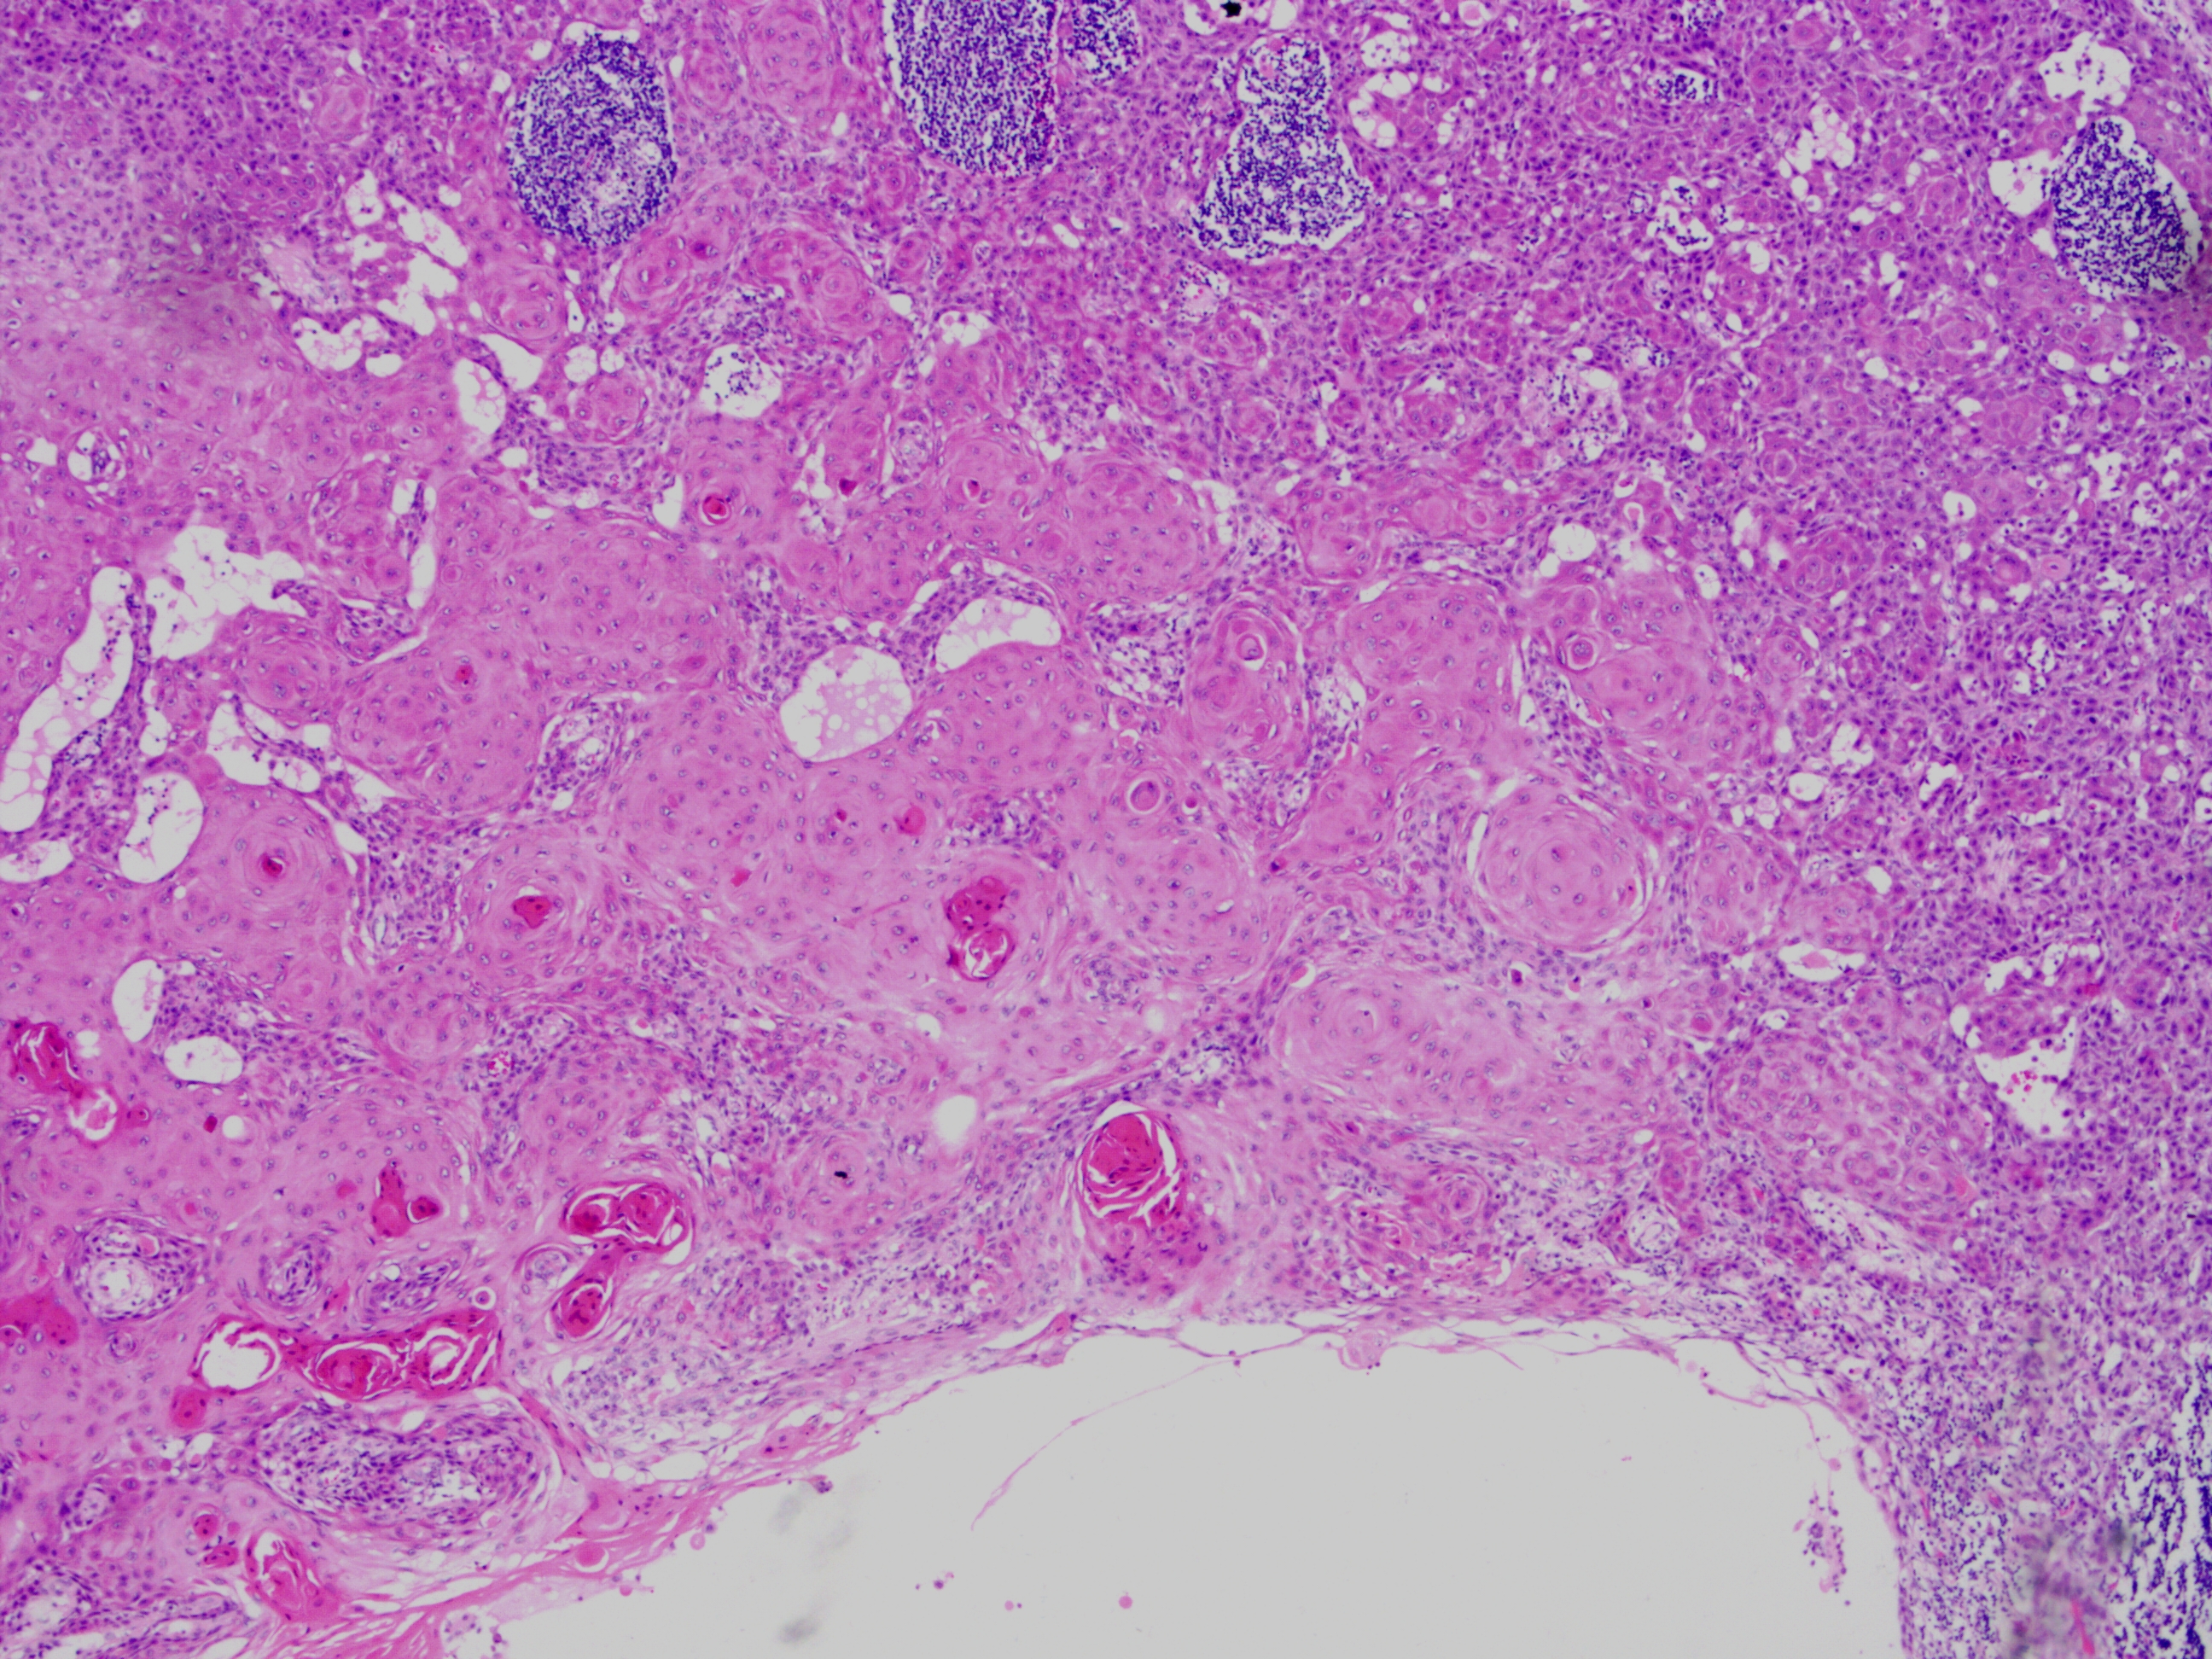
Above: total magnification 40×.
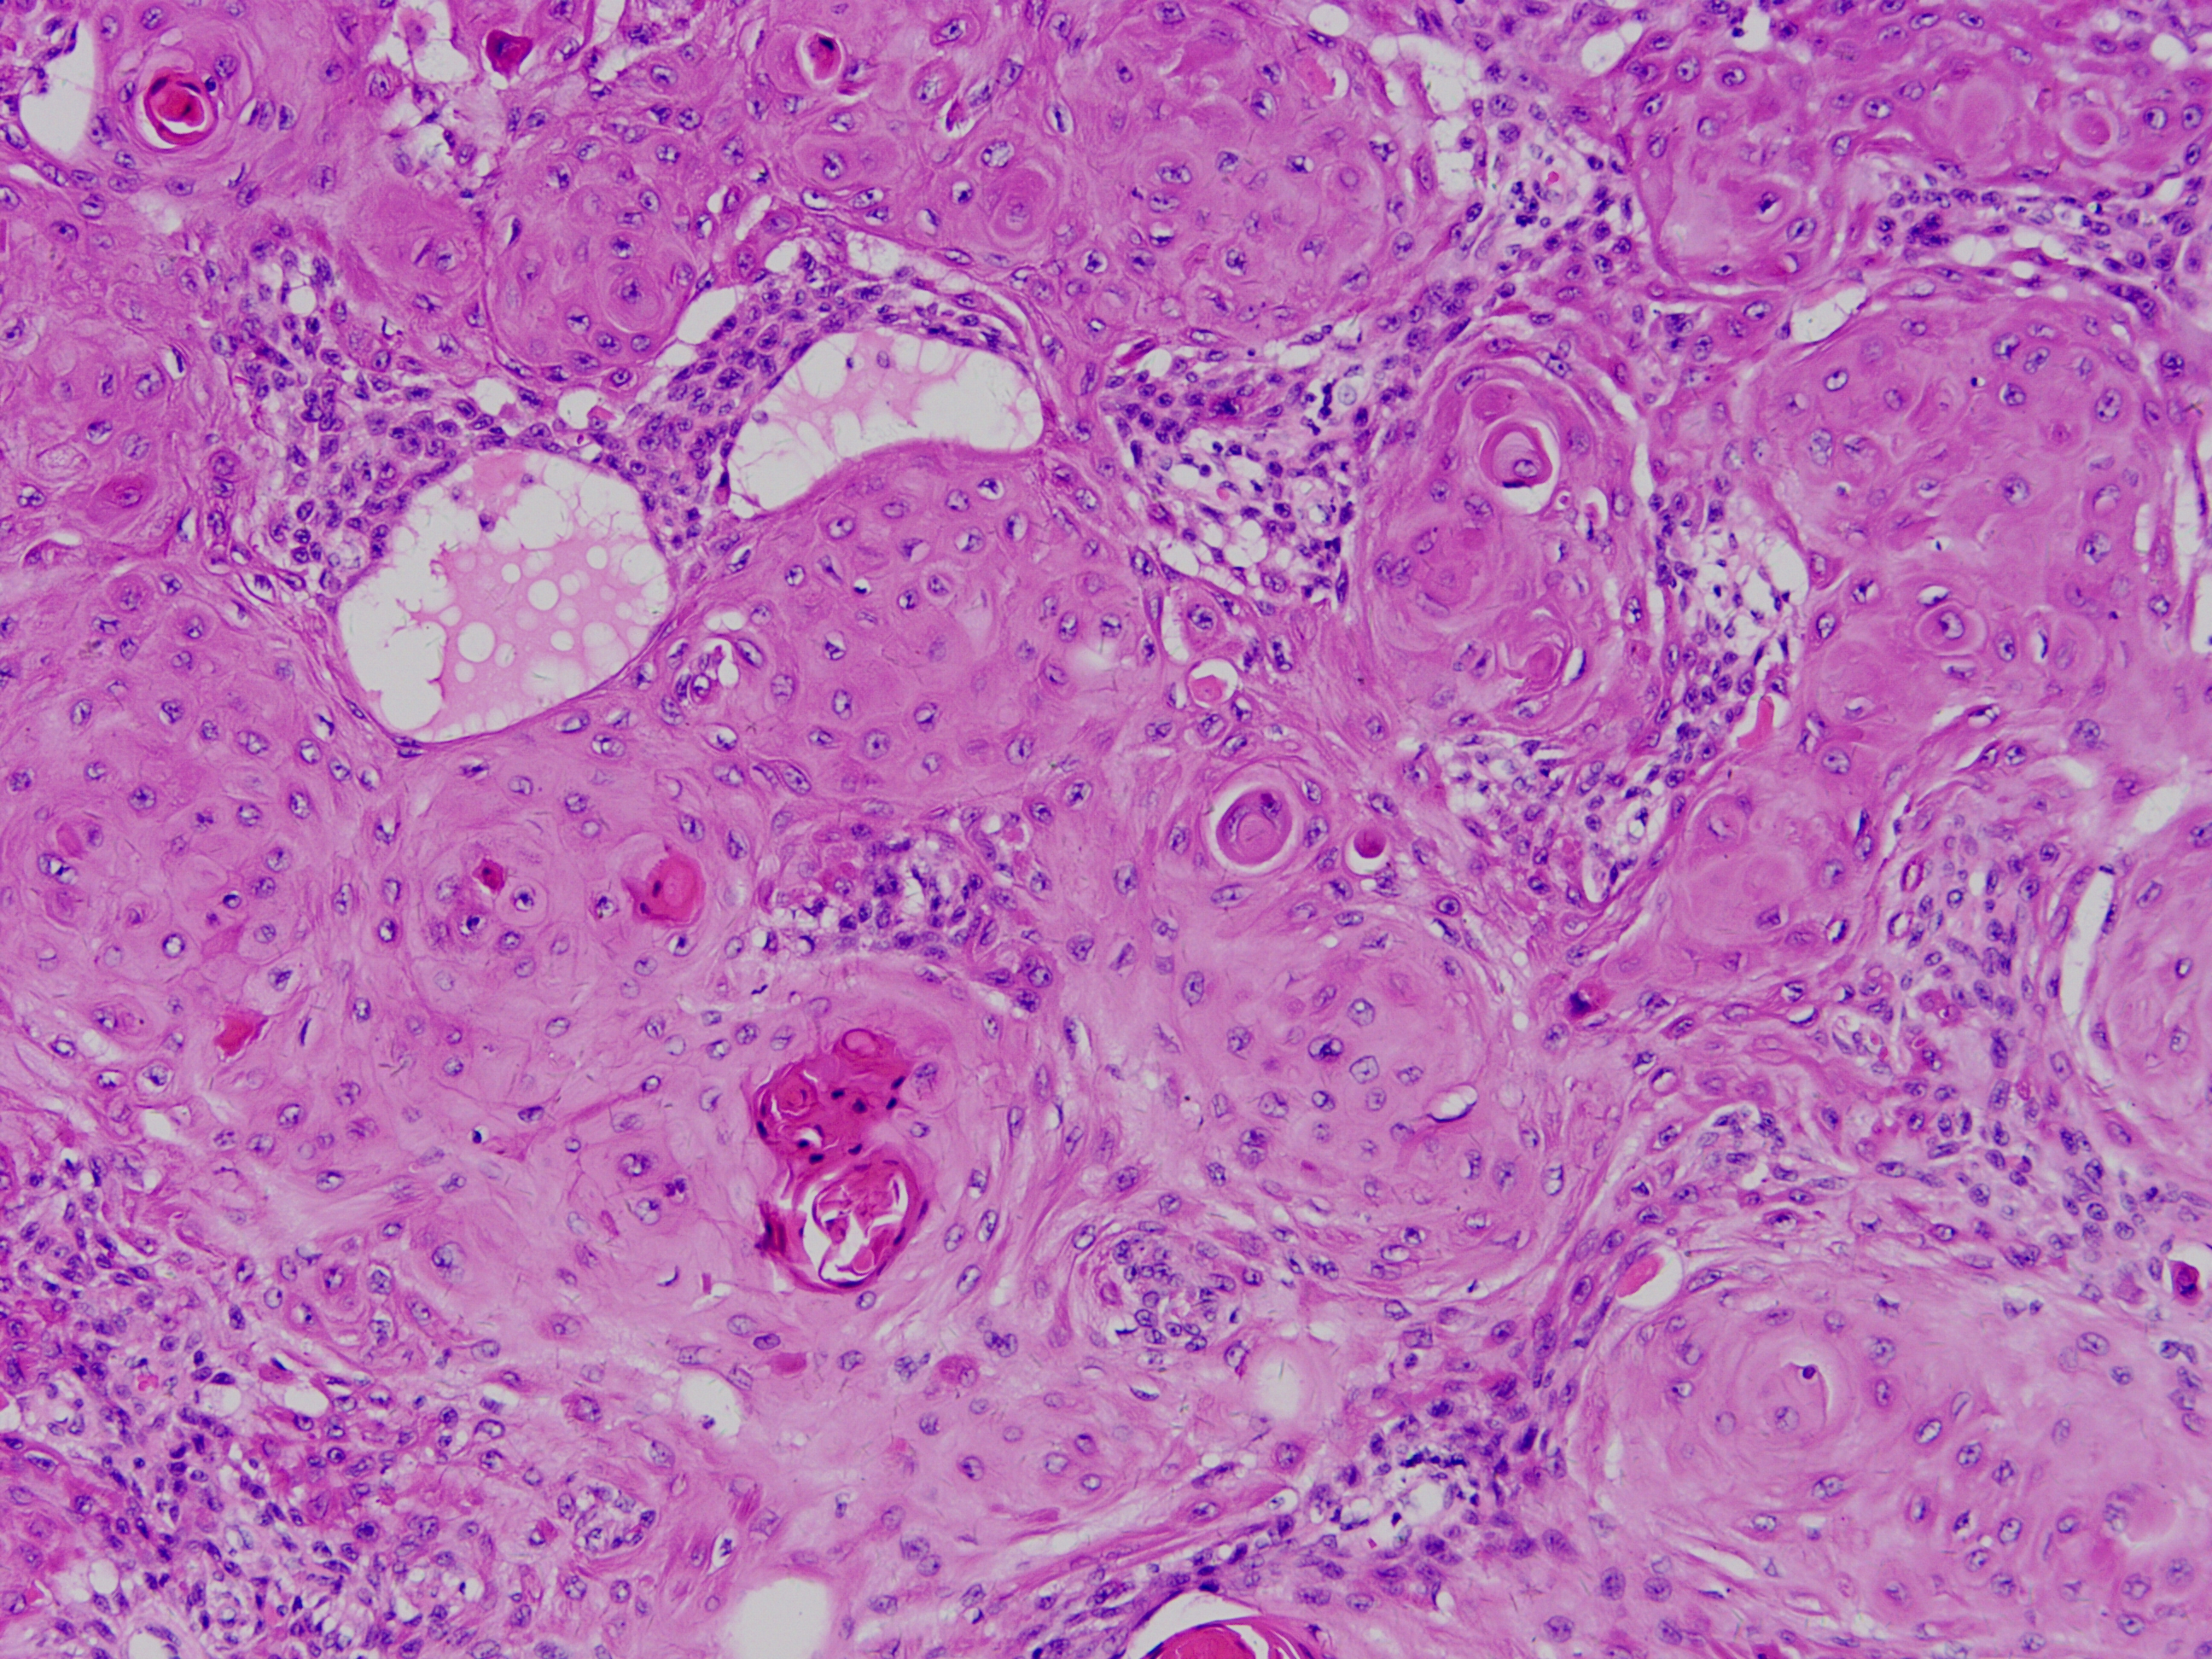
Above: total magnification 100×.
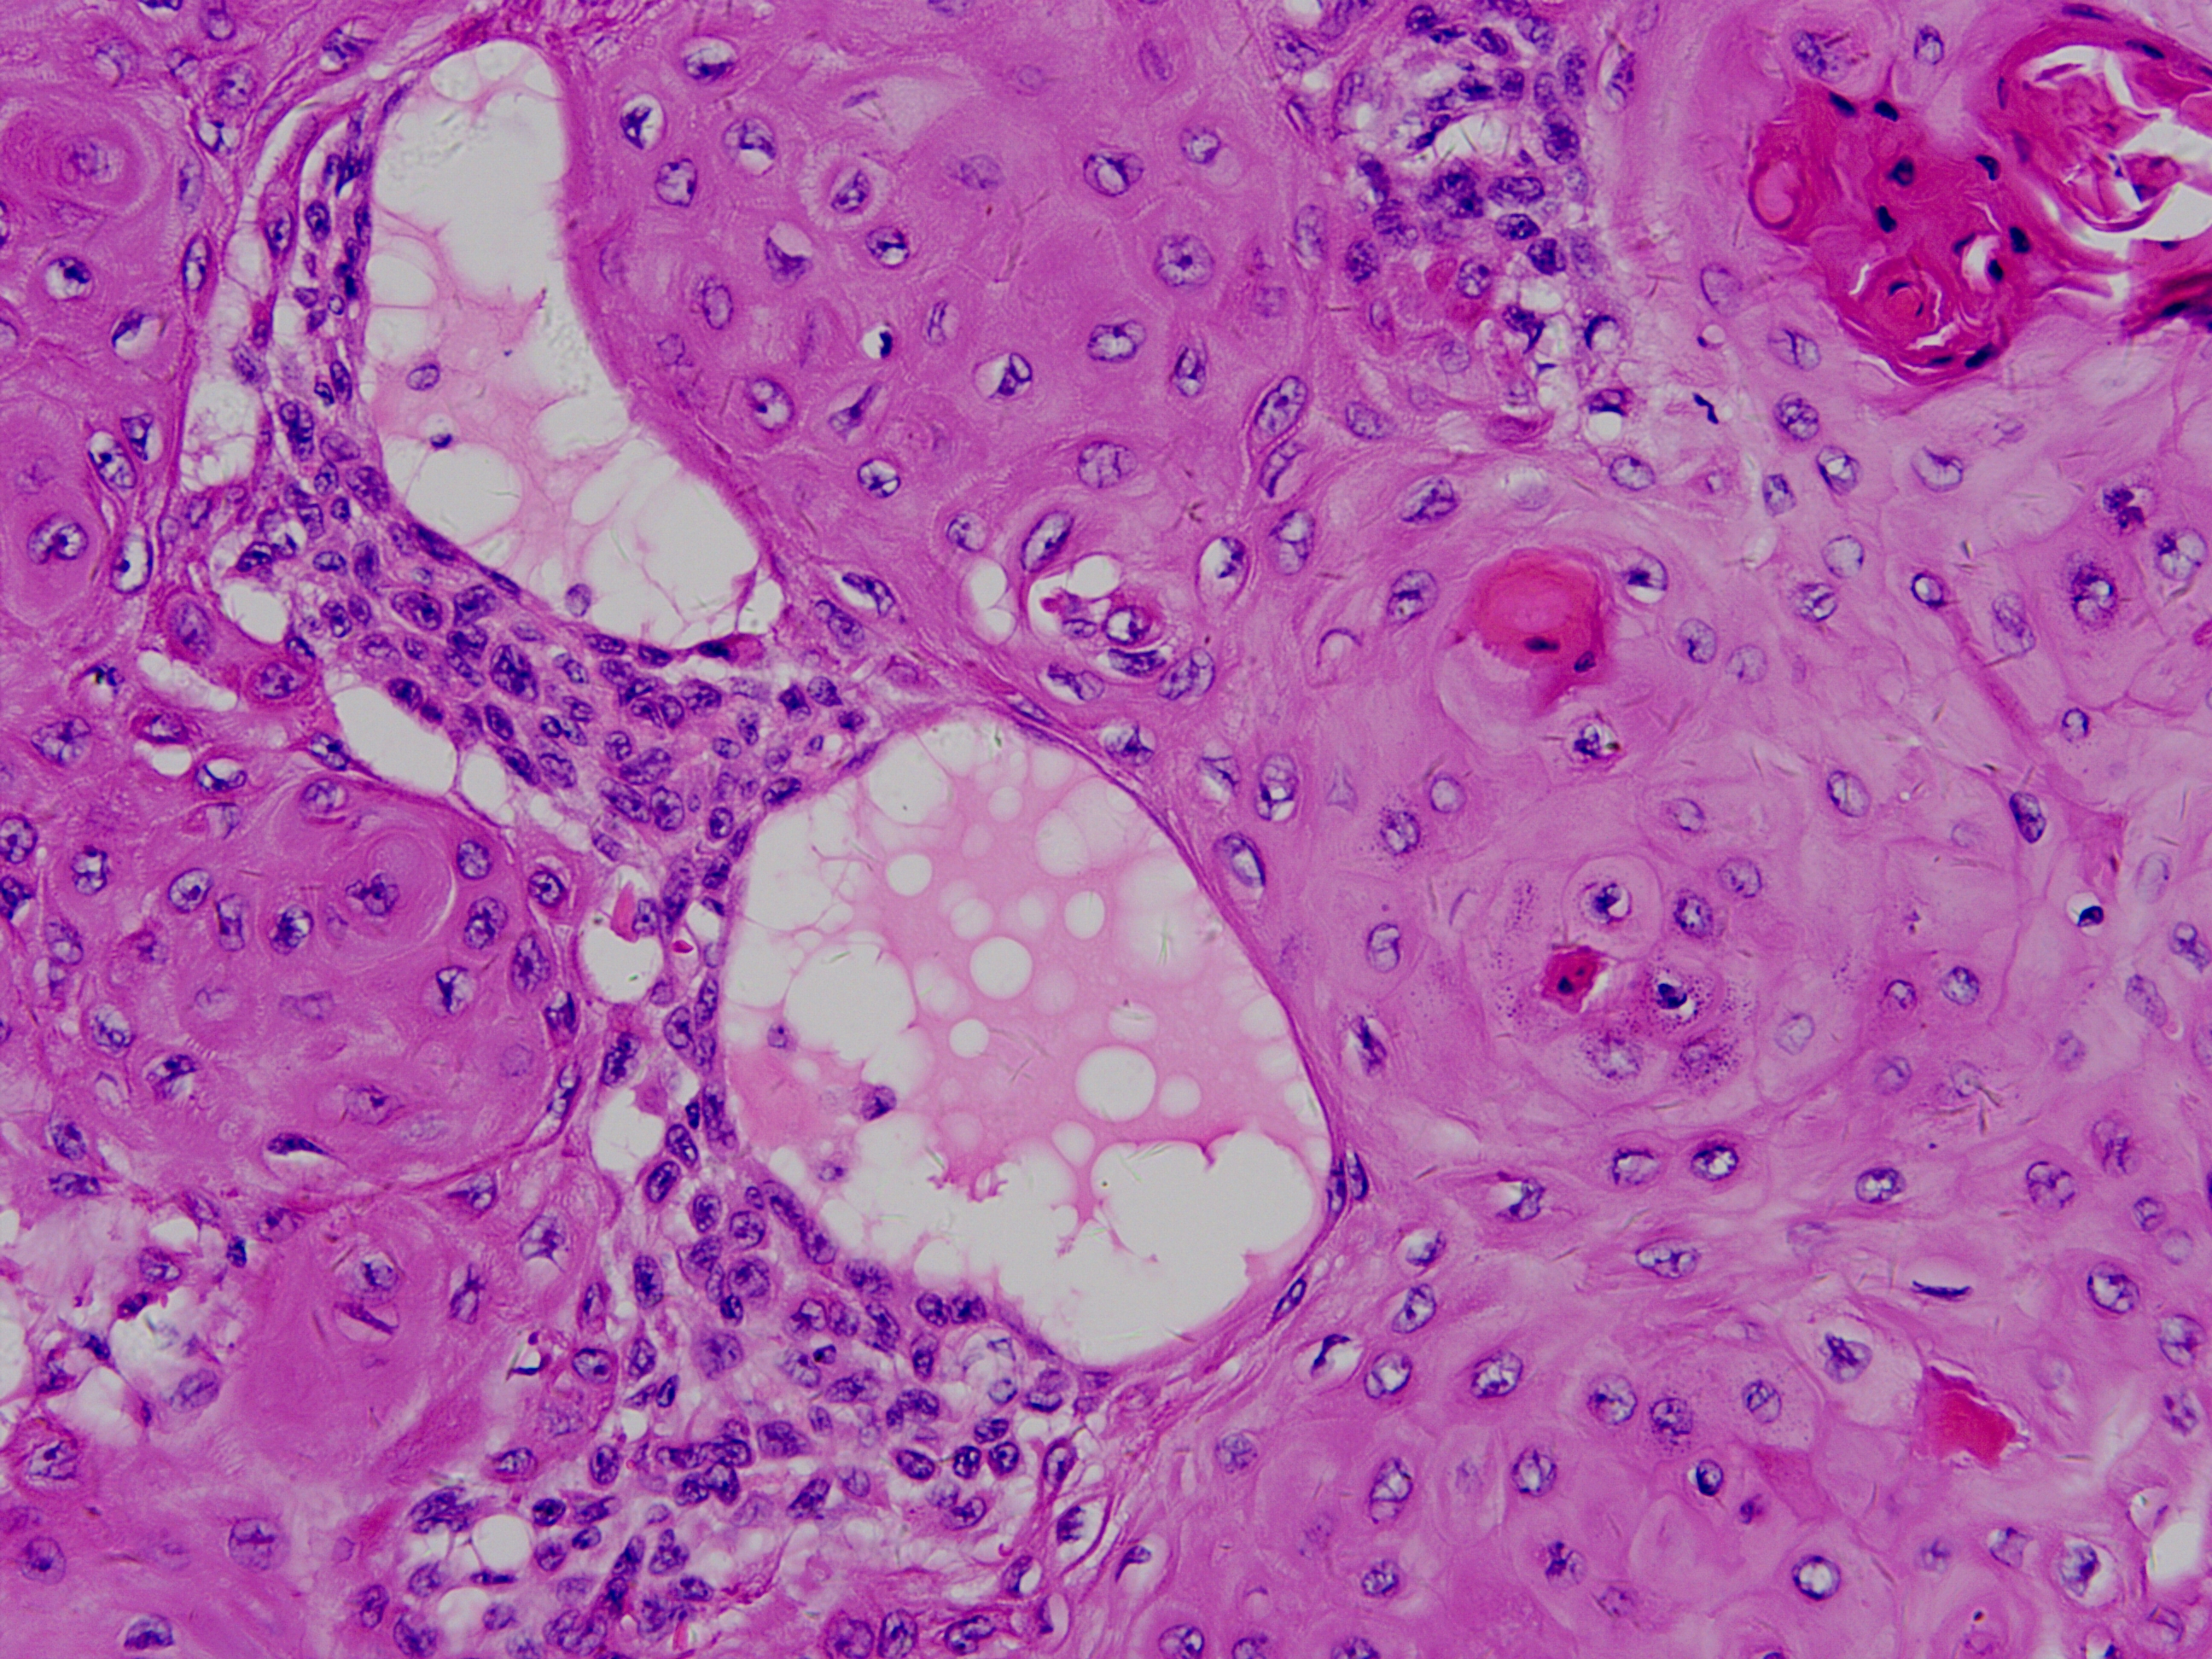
Above: total magnification 200×.
Hematoxylin and eosin section from the inner cheek, with the tumor core photographed through the microscope.
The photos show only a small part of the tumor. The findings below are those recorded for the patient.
{"diagnosis": "oral squamous cell carcinoma", "differentiation": "well differentiated", "recorded_in_chart": {"vascular_invasion": false, "perineural_invasion": false, "lymph_node_metastasis": true, "resection_margin": "negative"}}